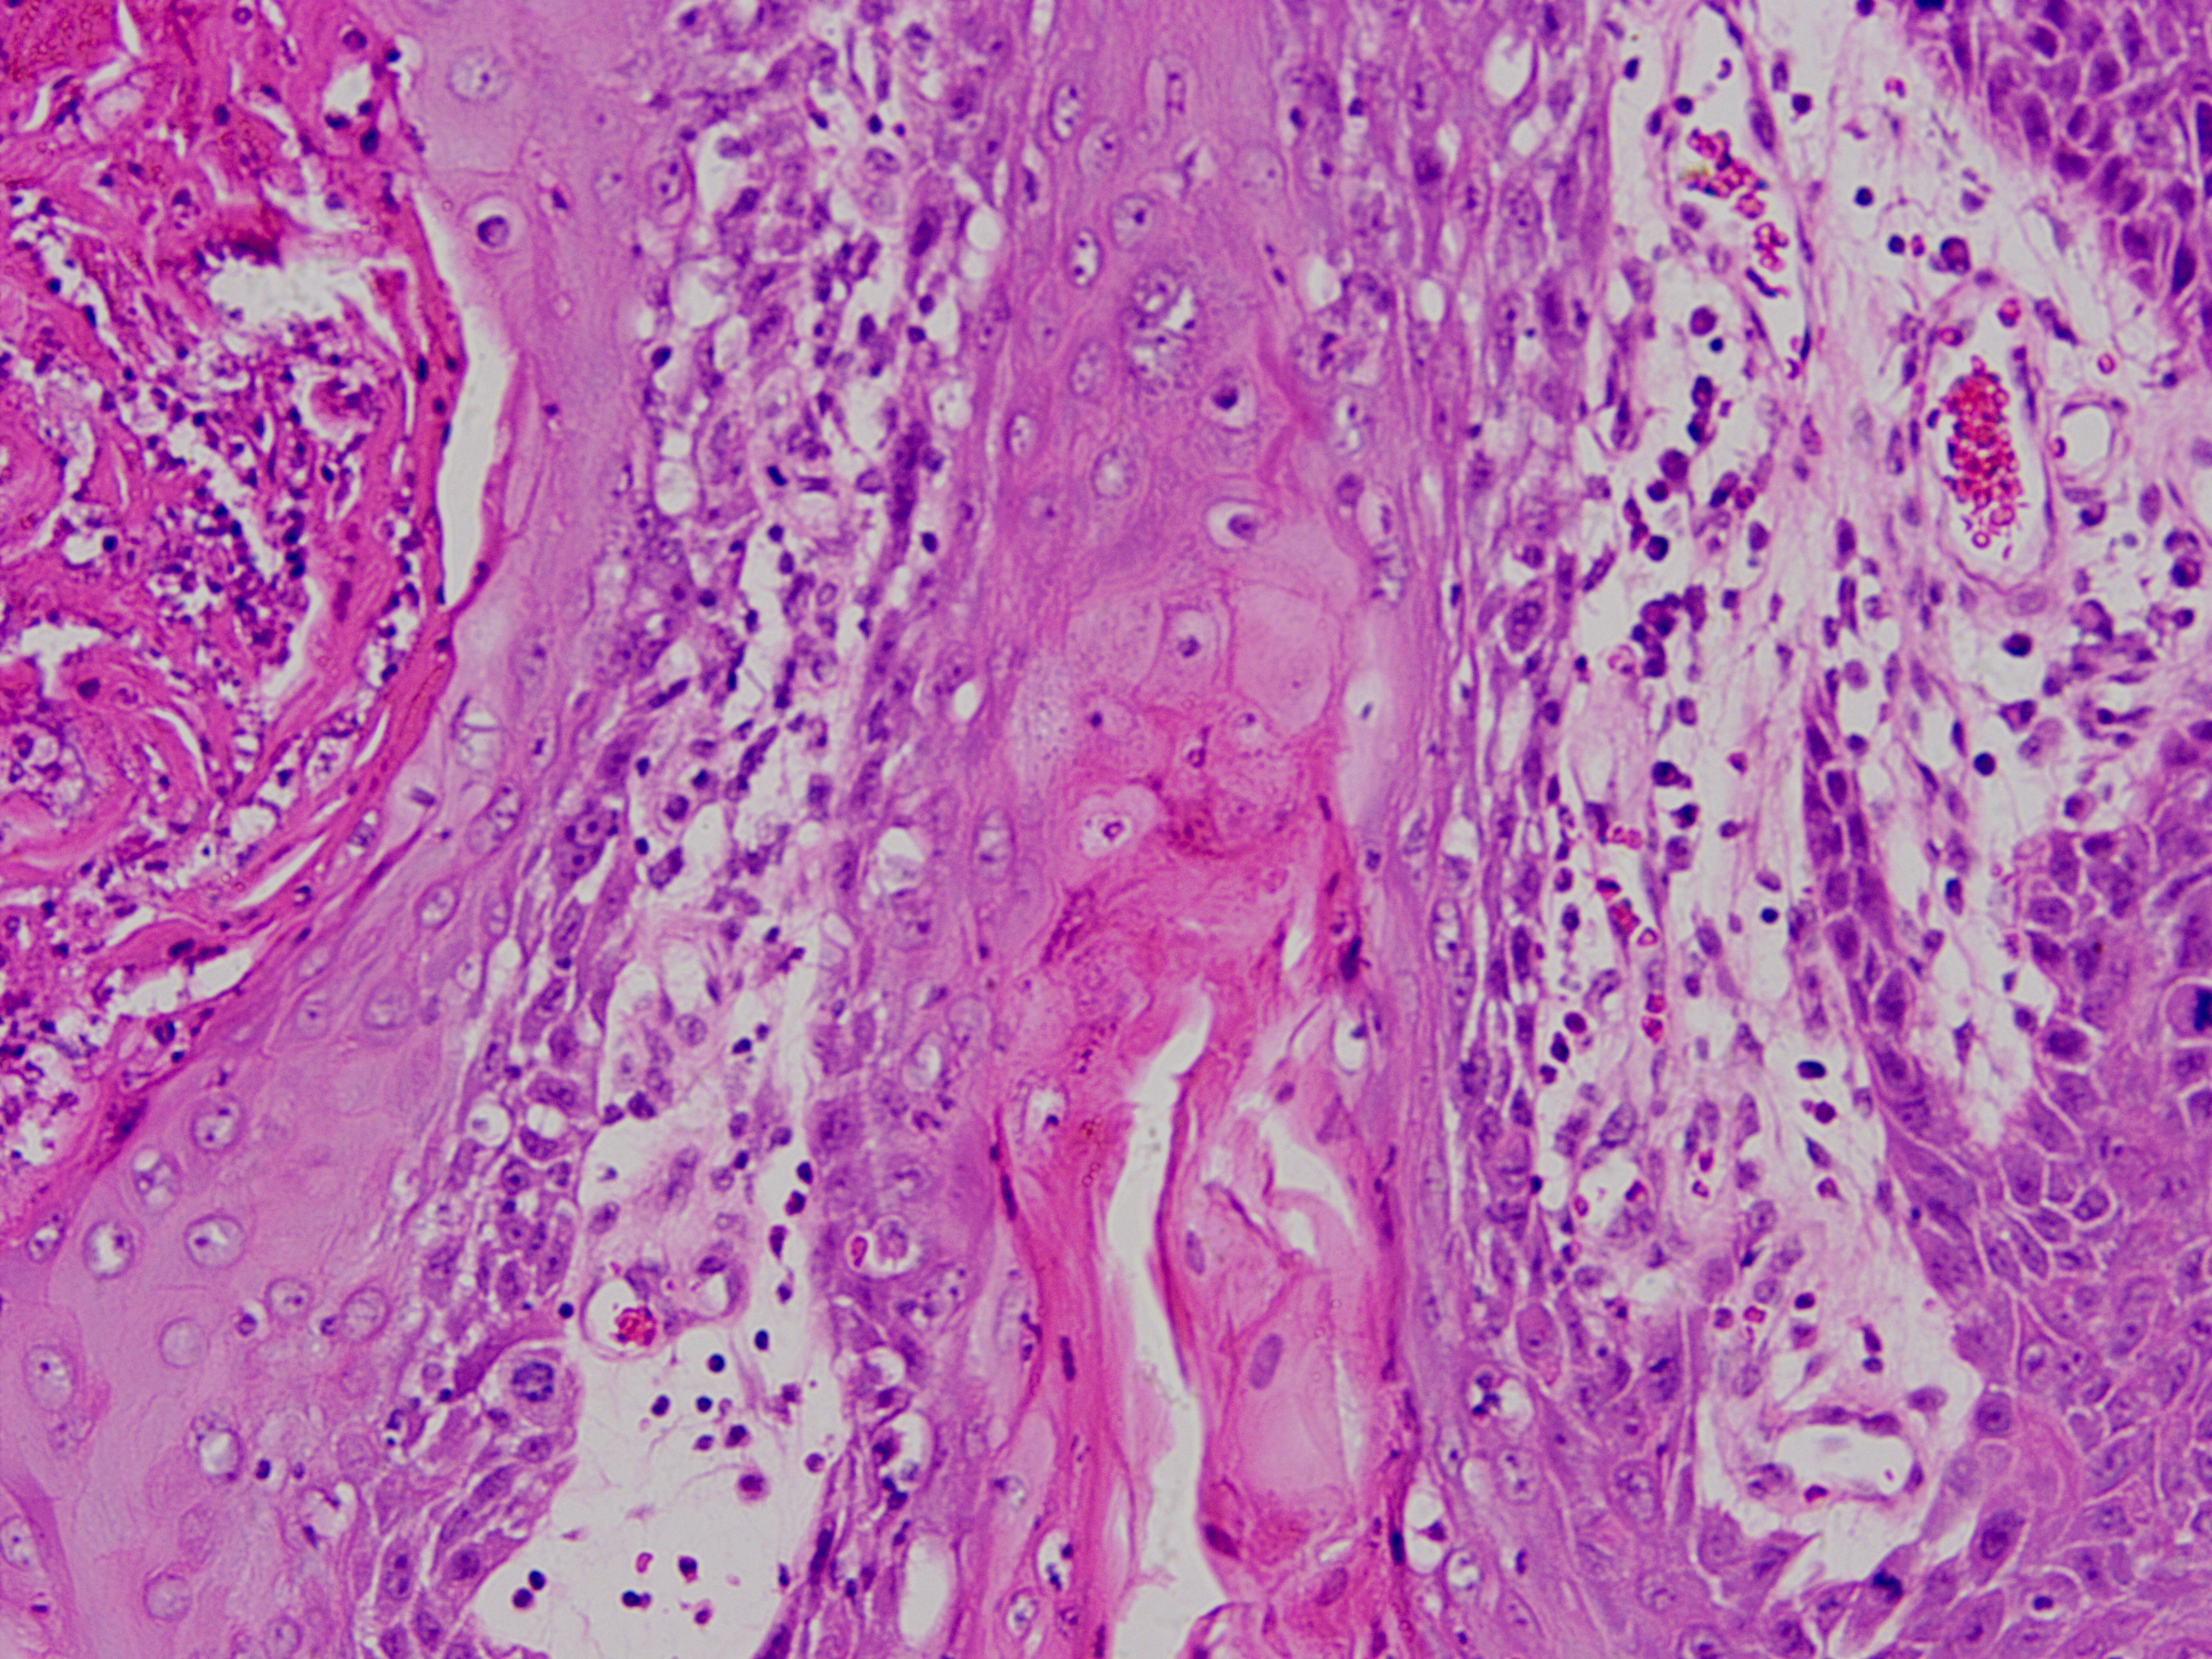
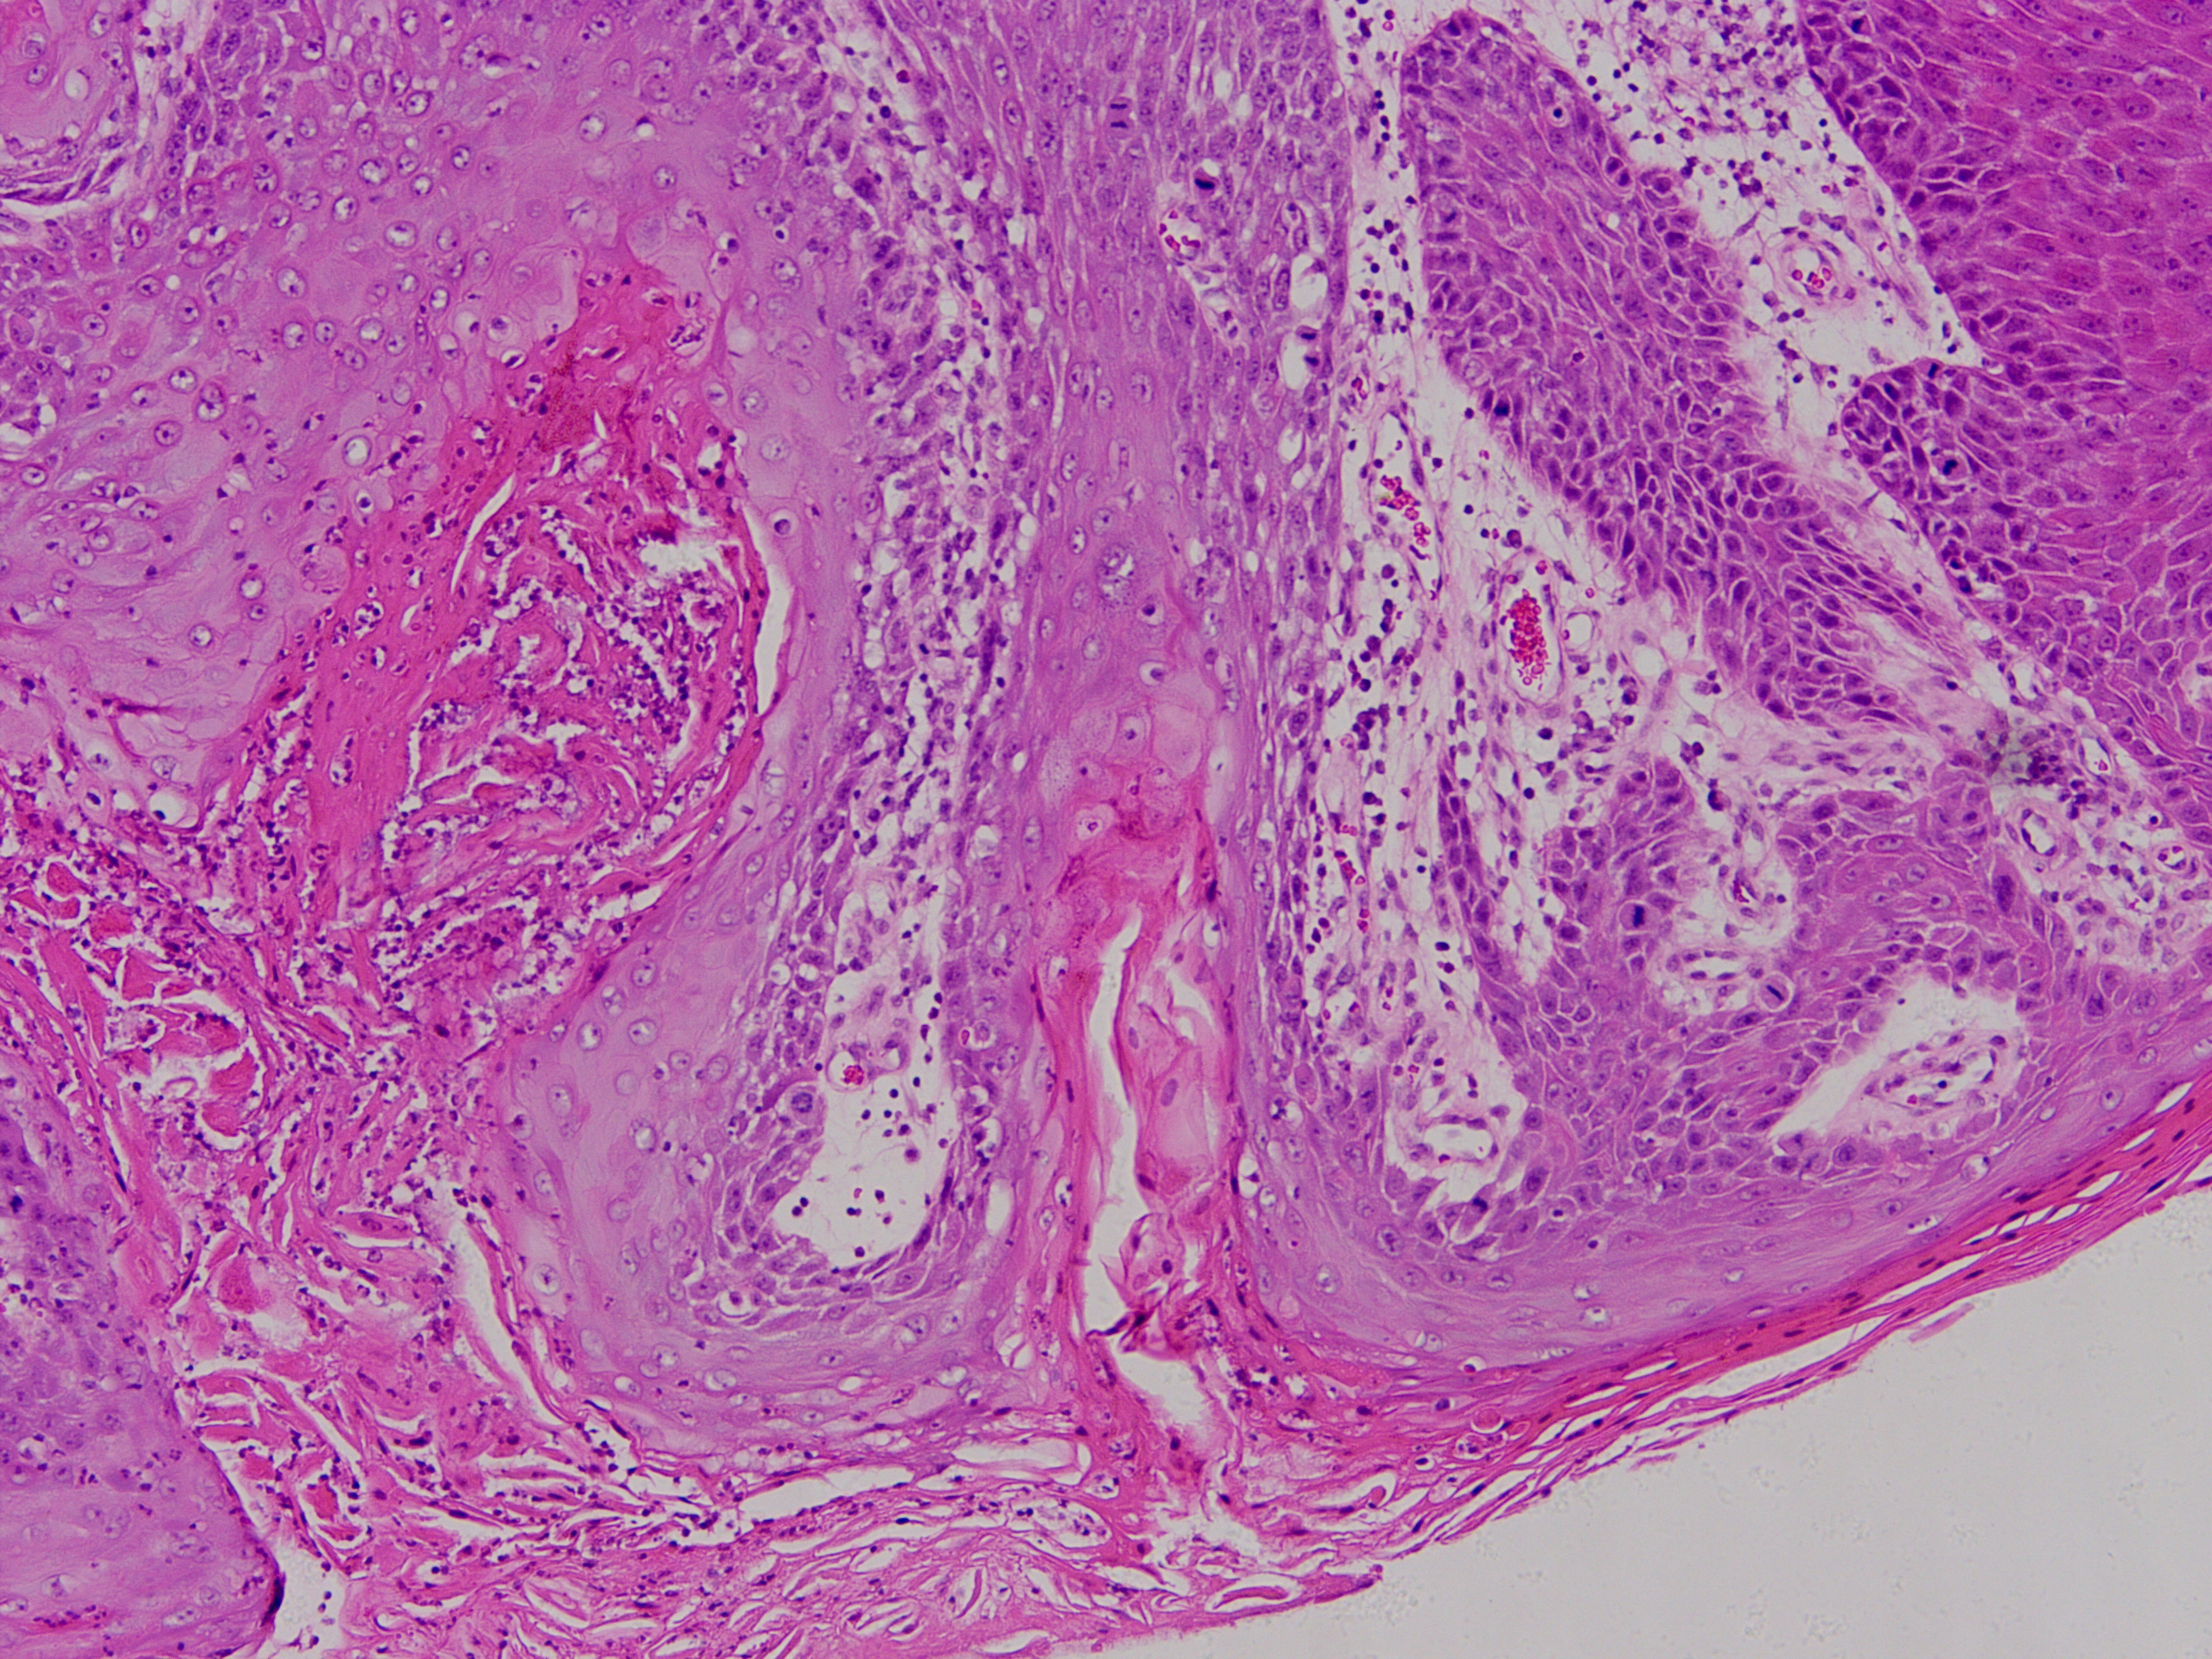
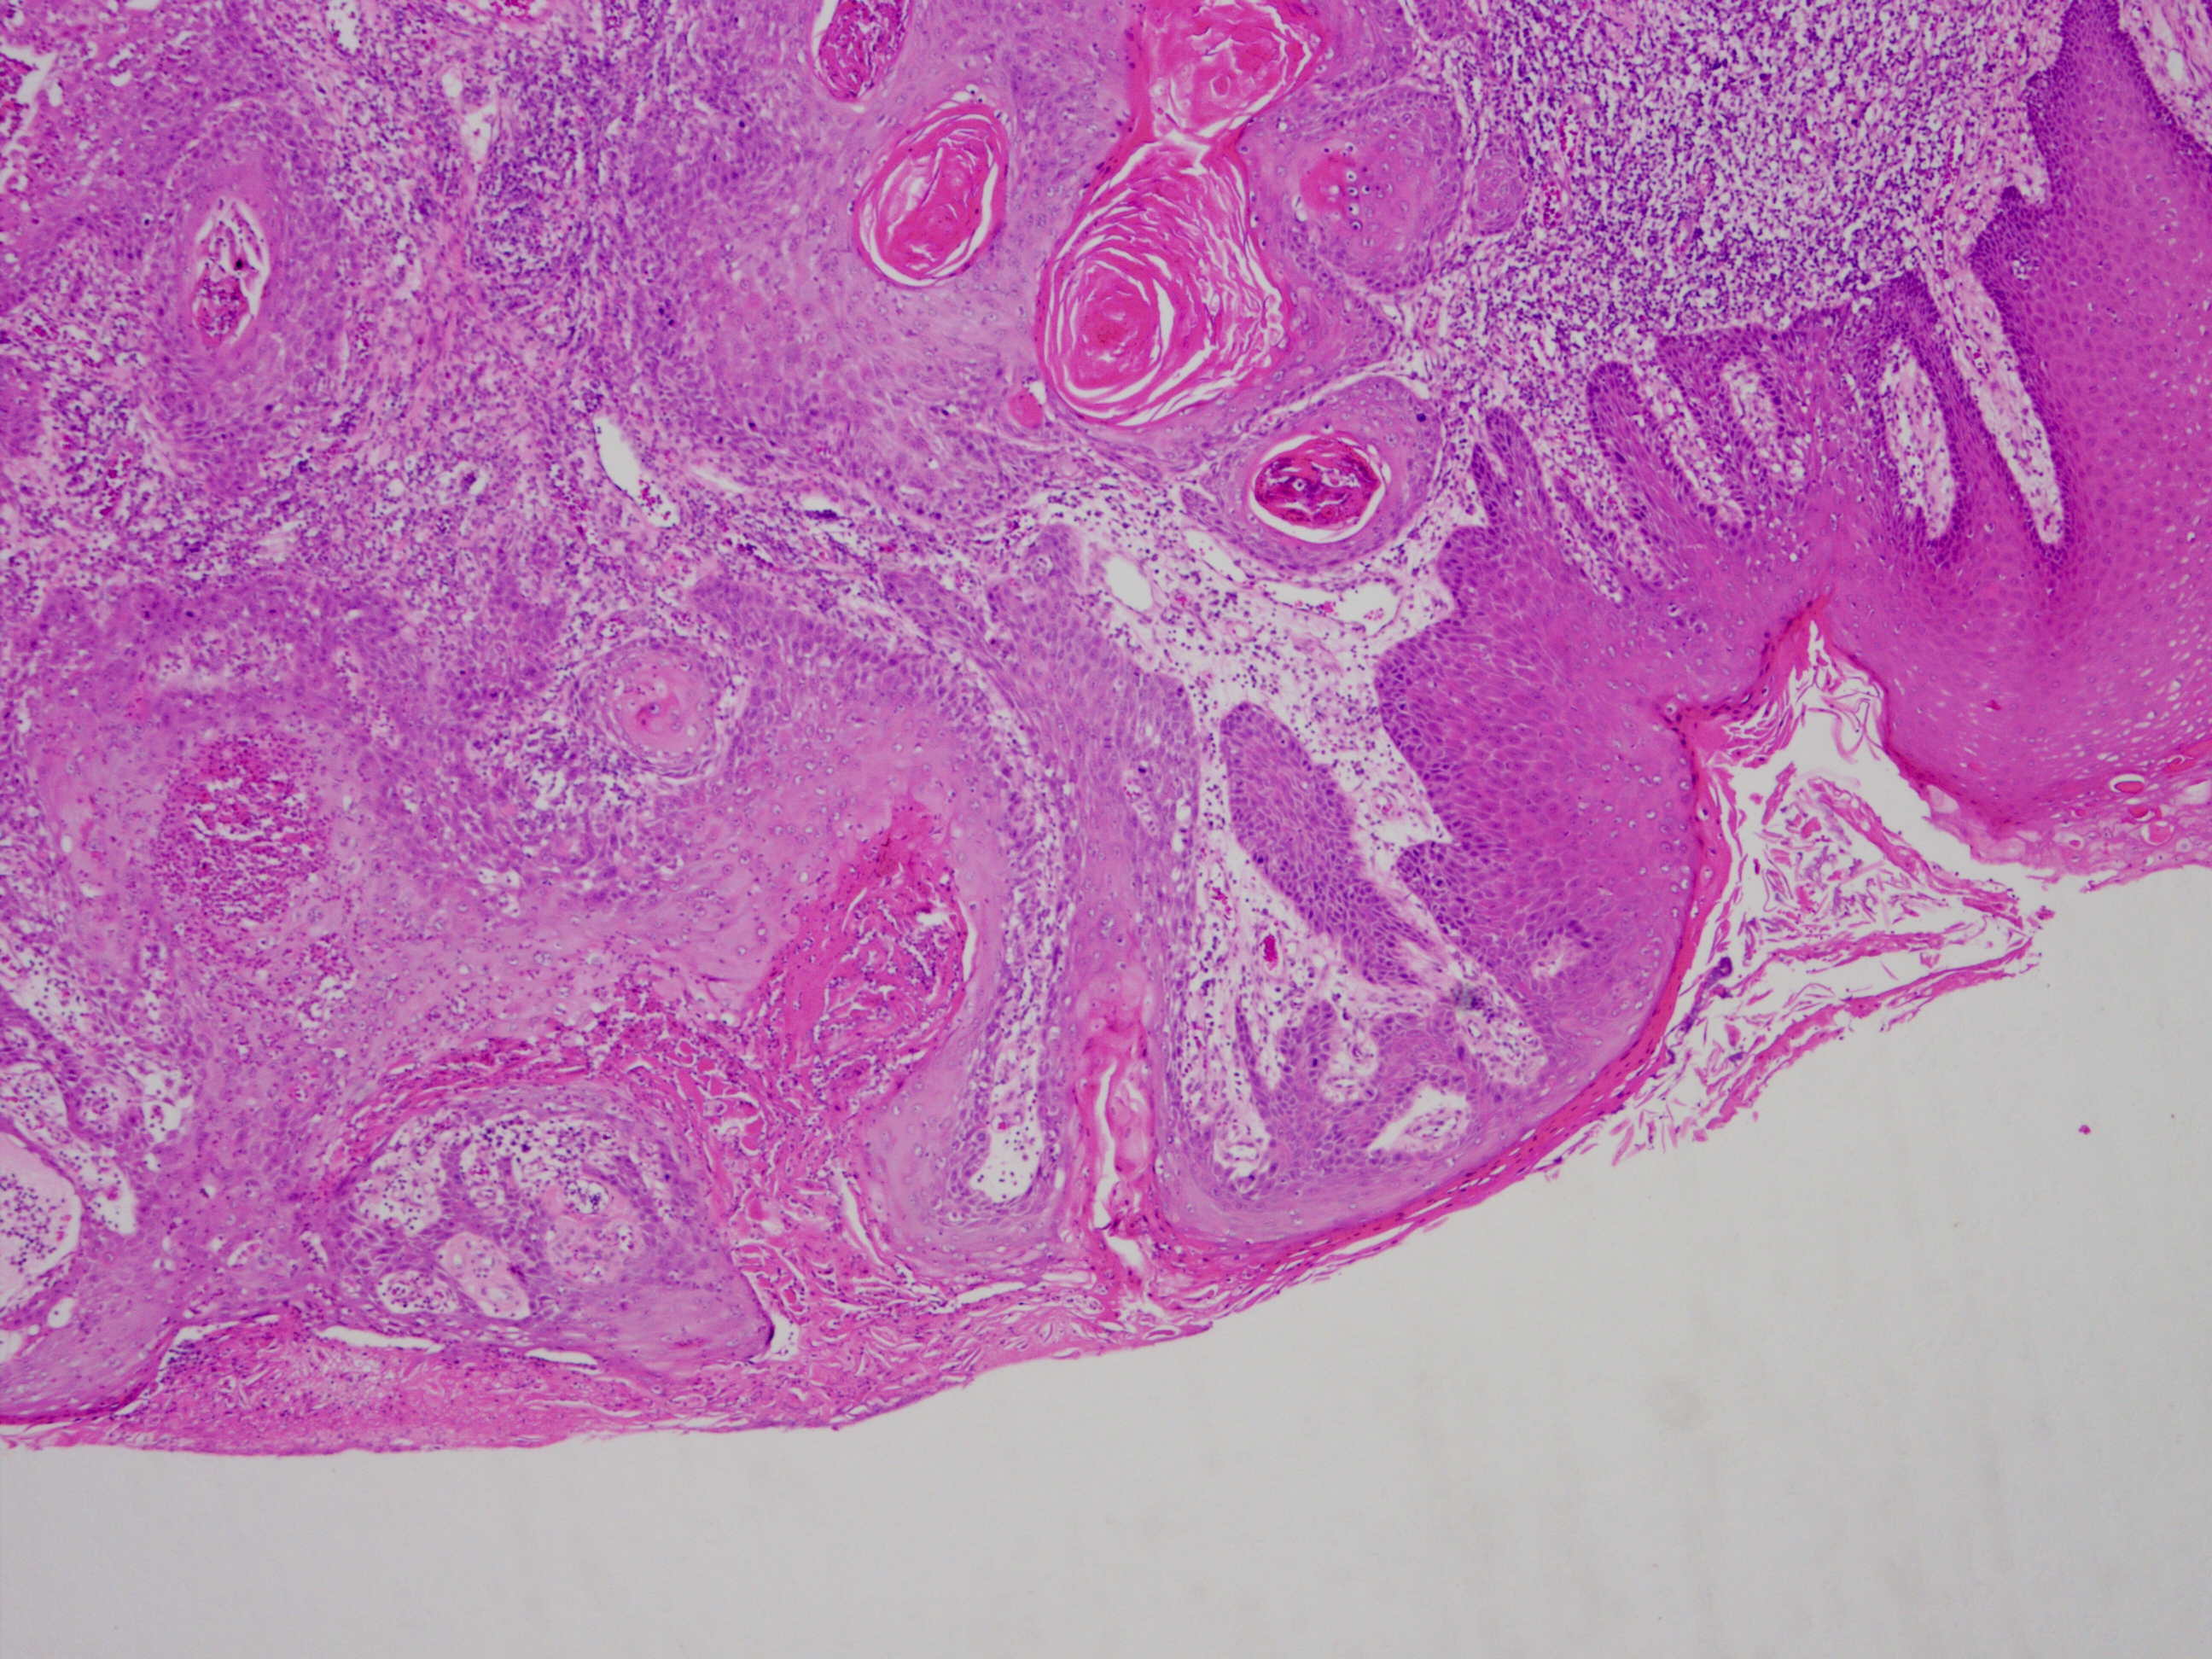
Paraffin section from the tongue, H&E: three microscope photos from the tumor at ×200, ×100 and ×40, in that order.
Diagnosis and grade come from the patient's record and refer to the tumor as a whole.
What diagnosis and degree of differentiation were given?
Moderately differentiated oral squamous cell carcinoma.